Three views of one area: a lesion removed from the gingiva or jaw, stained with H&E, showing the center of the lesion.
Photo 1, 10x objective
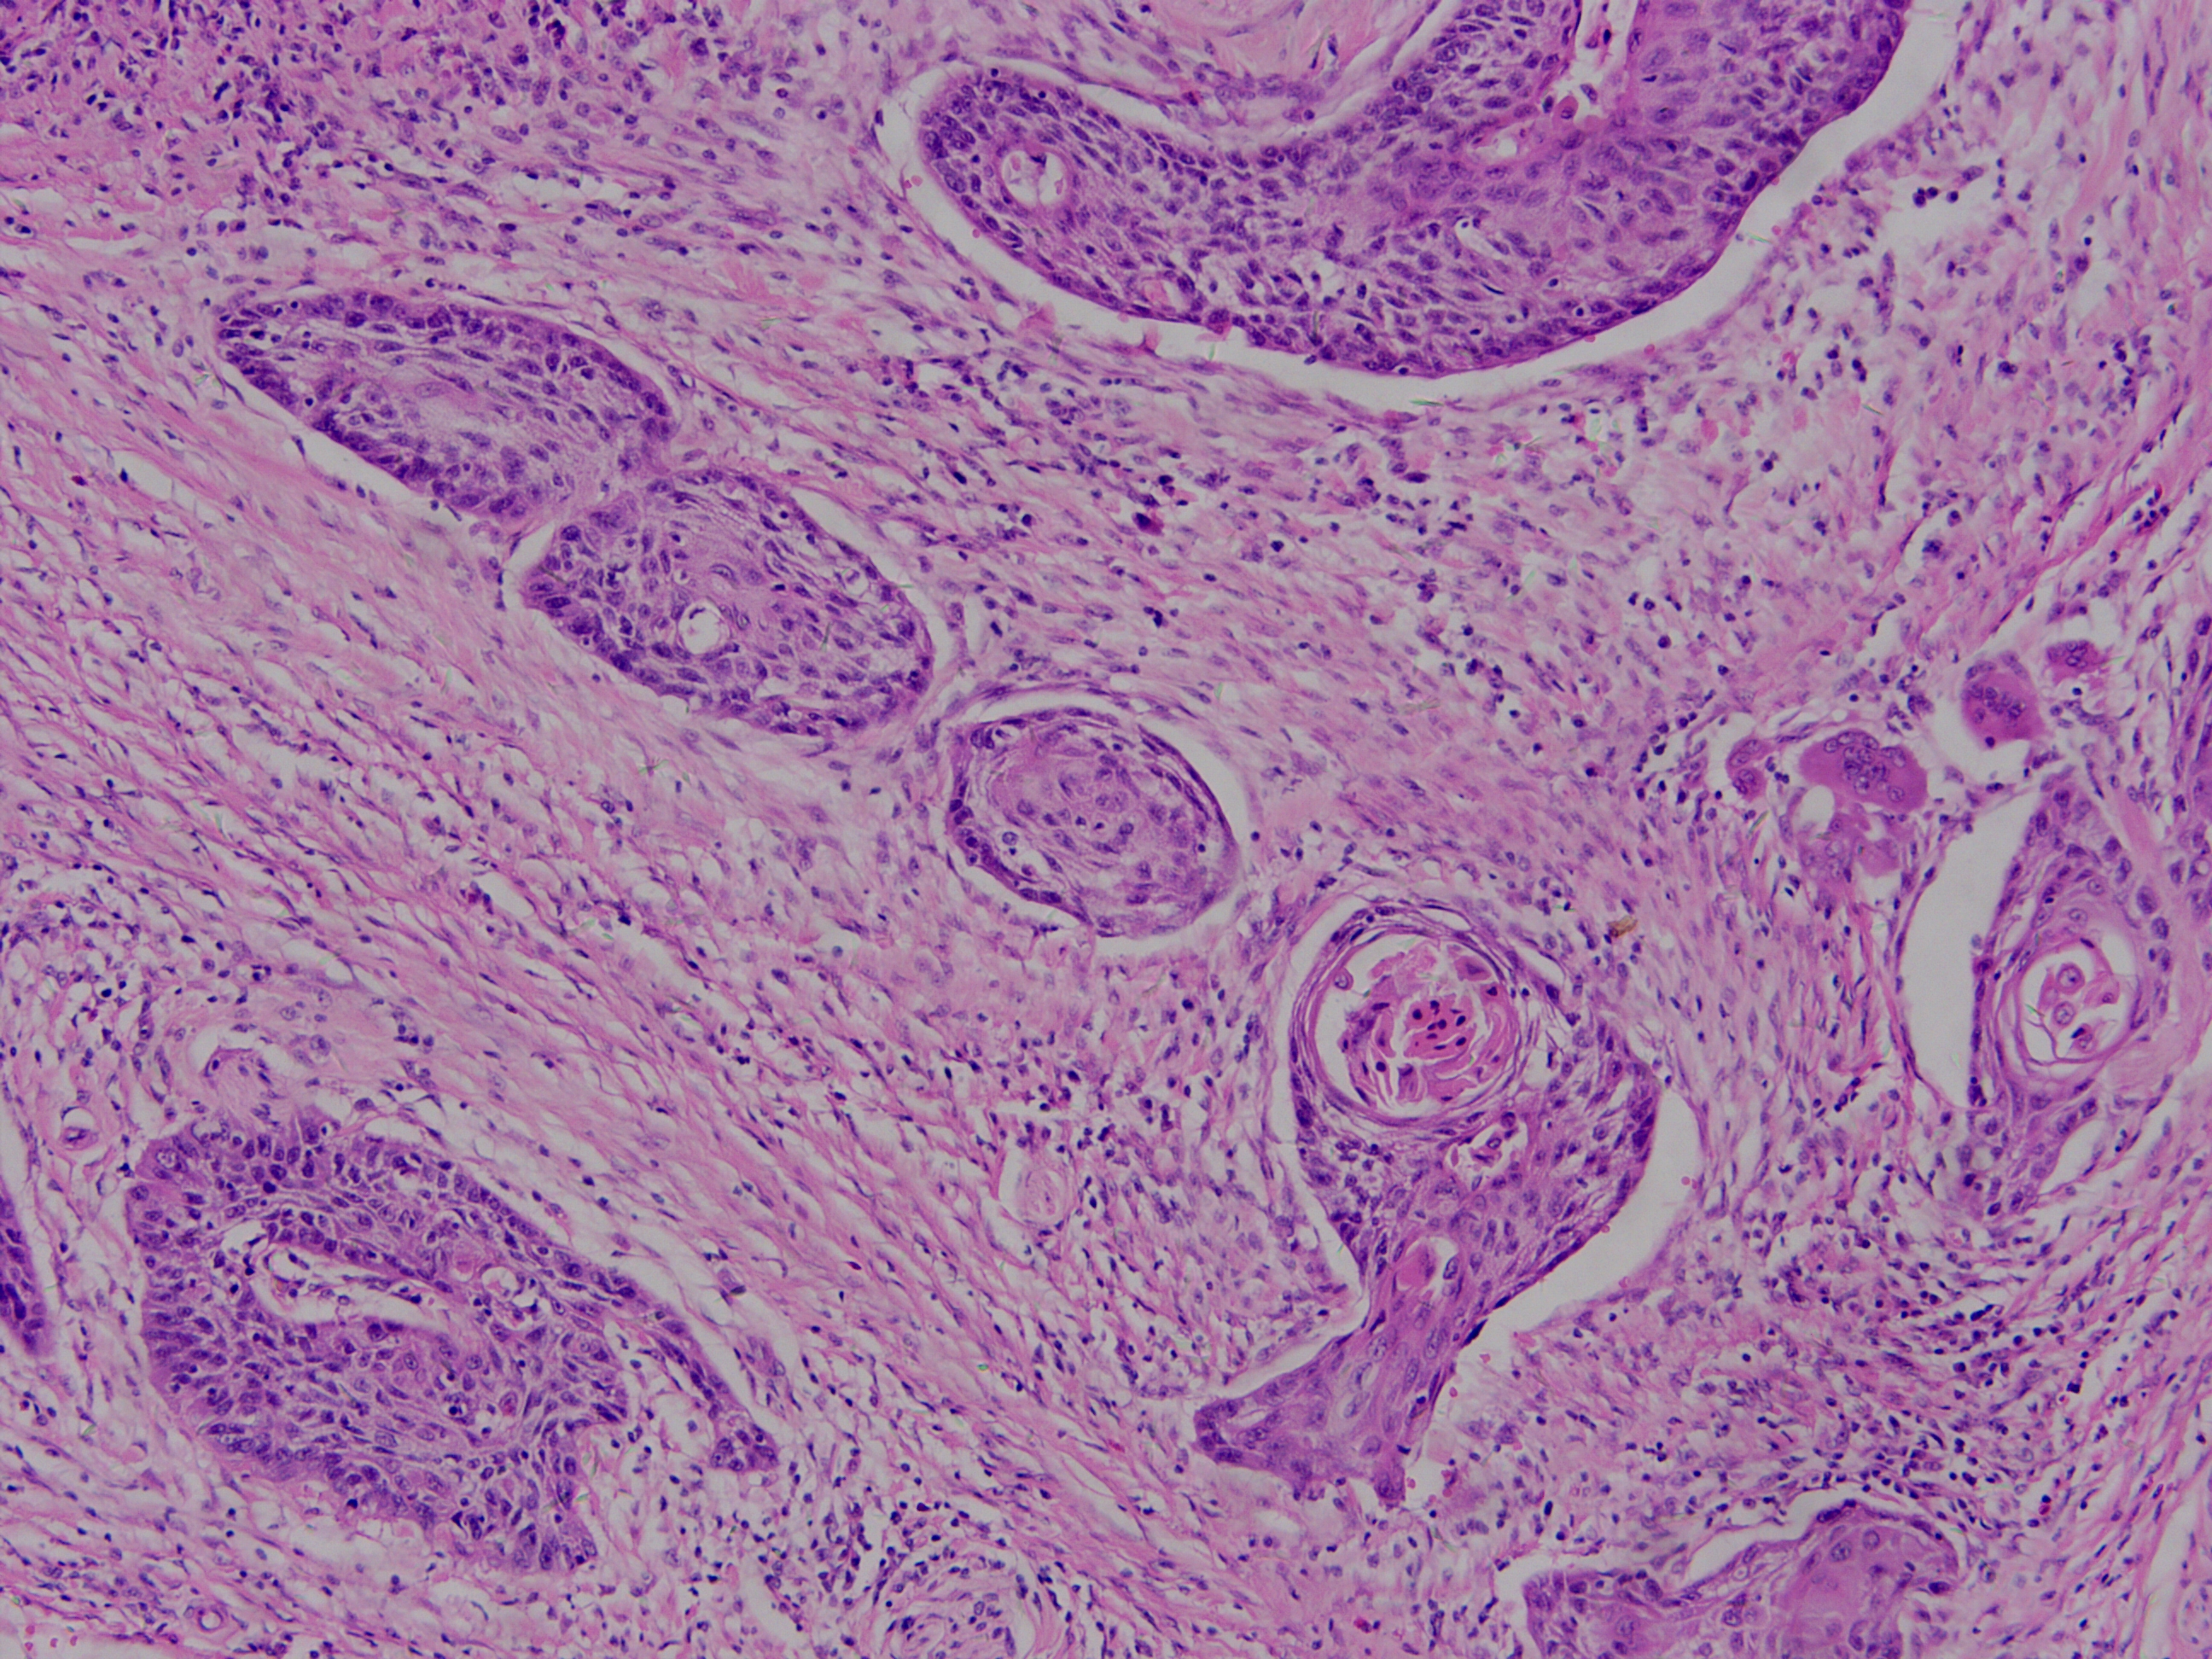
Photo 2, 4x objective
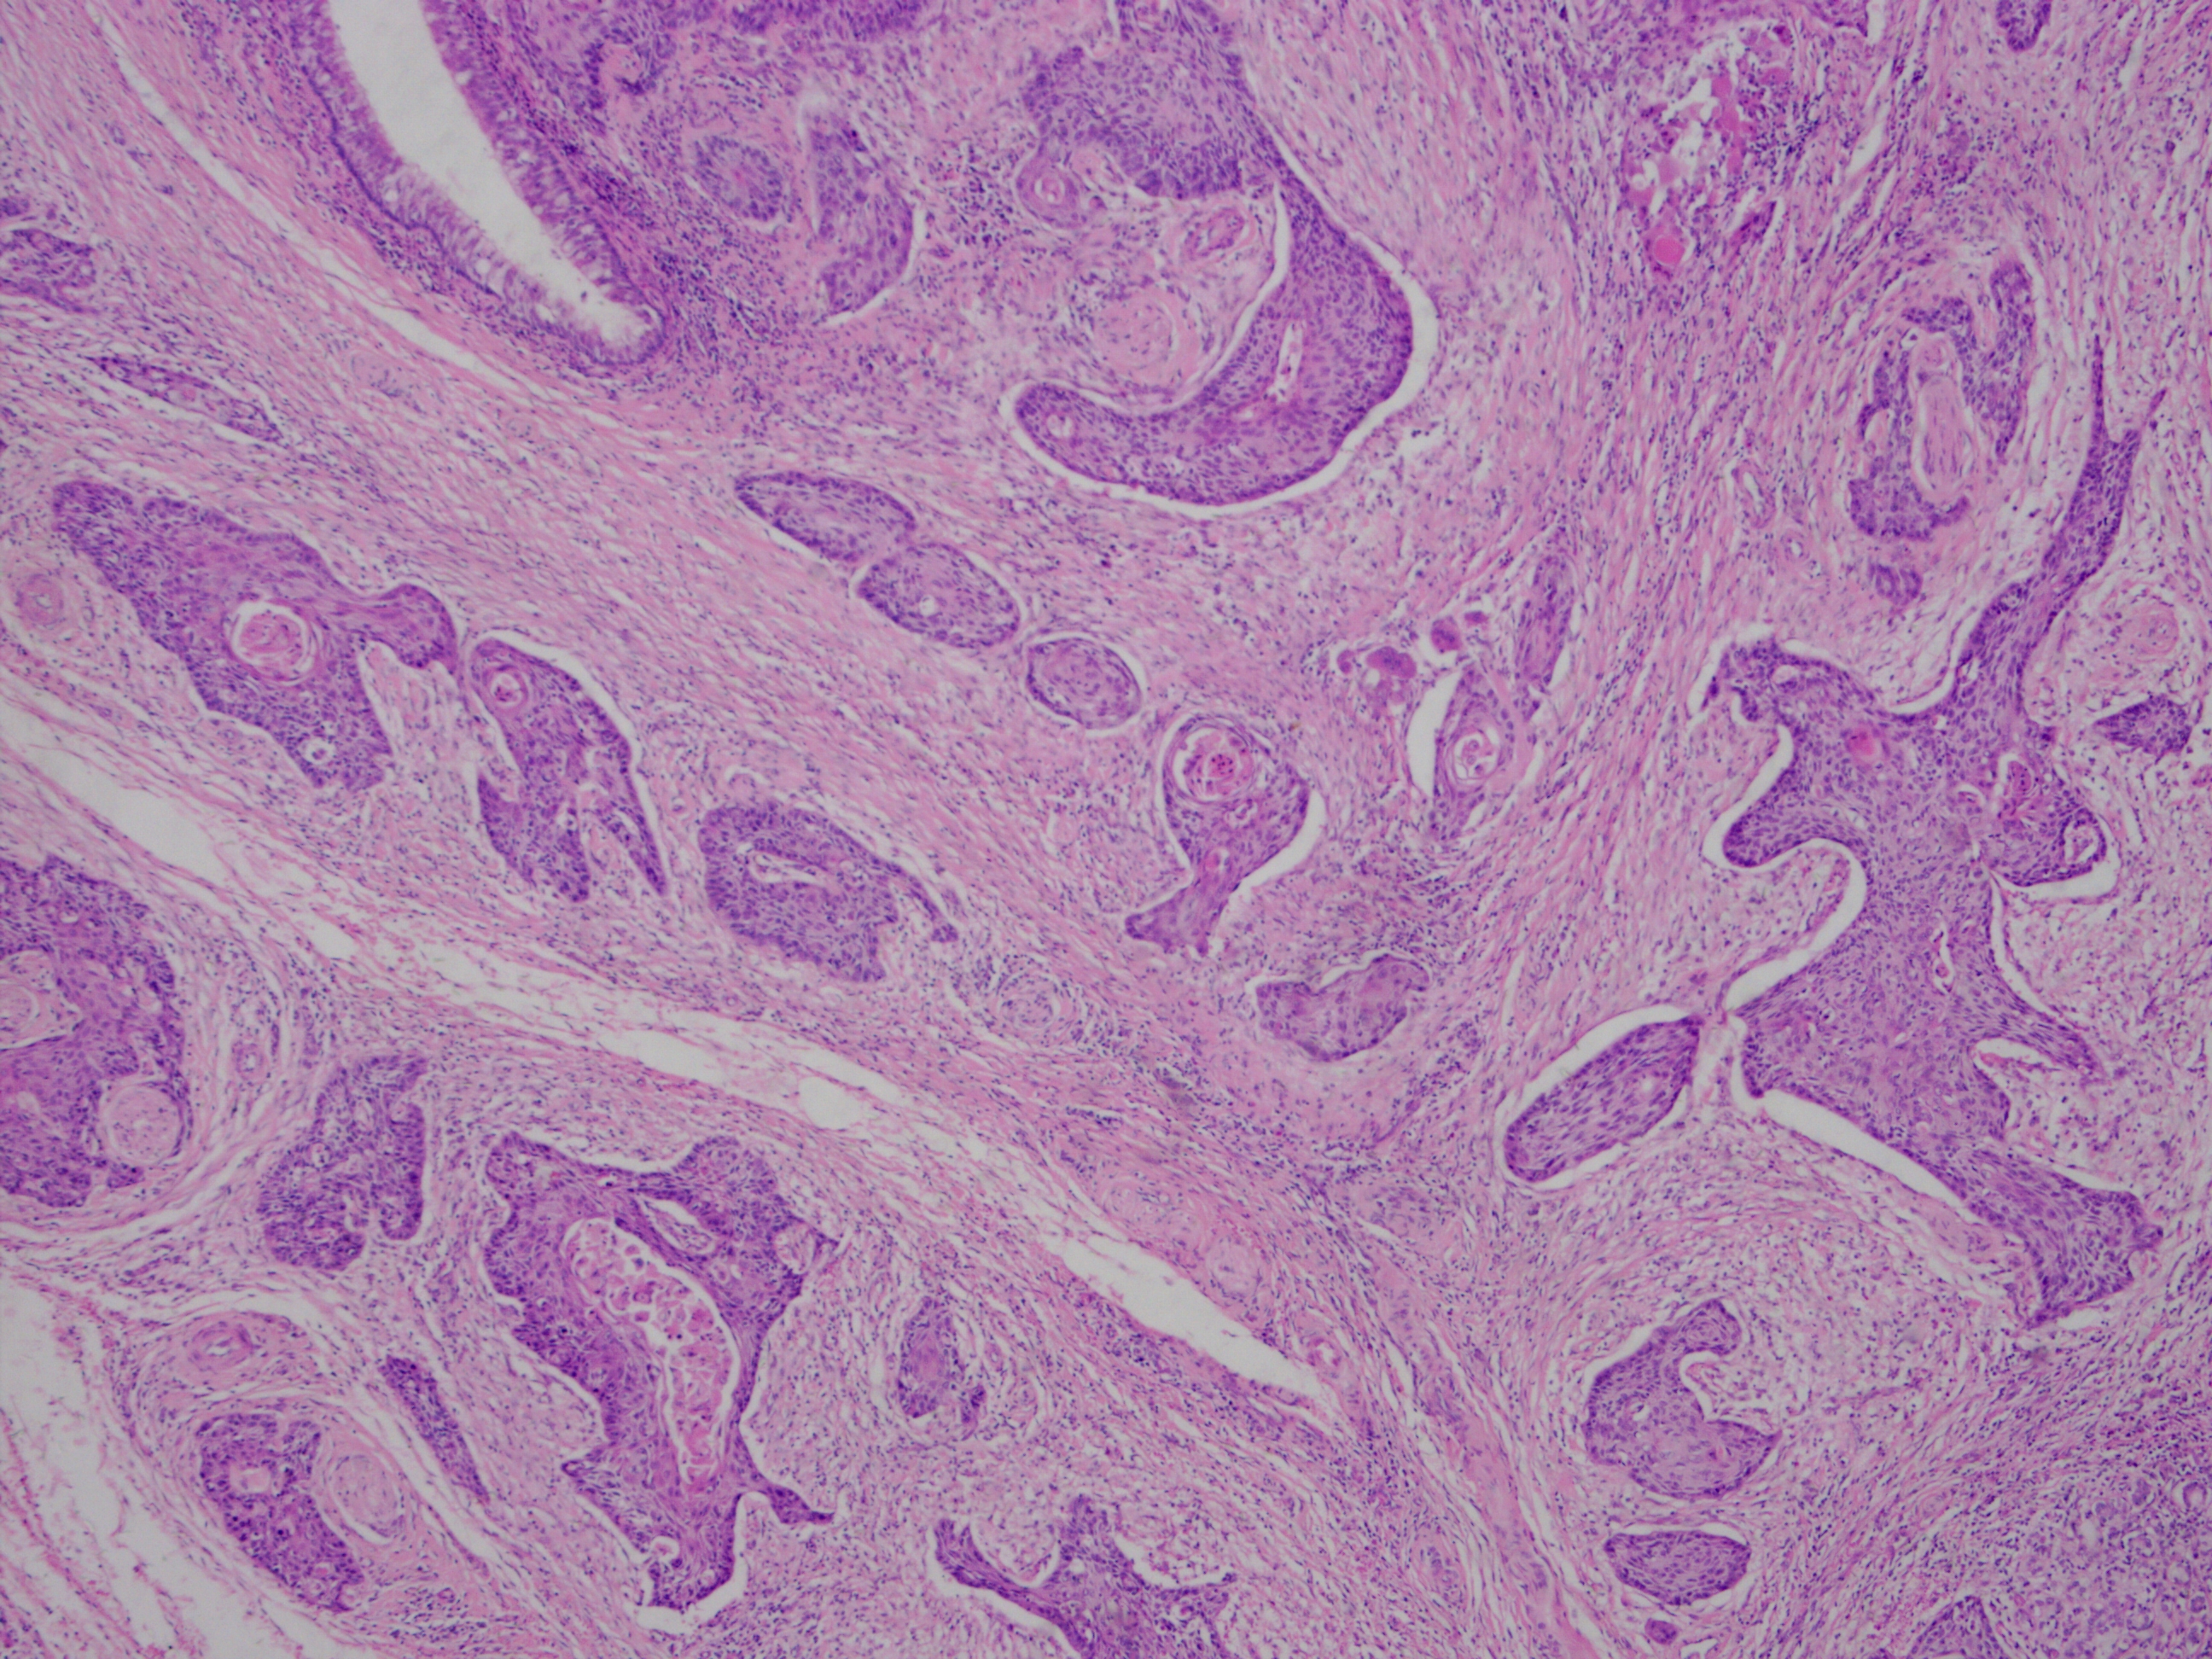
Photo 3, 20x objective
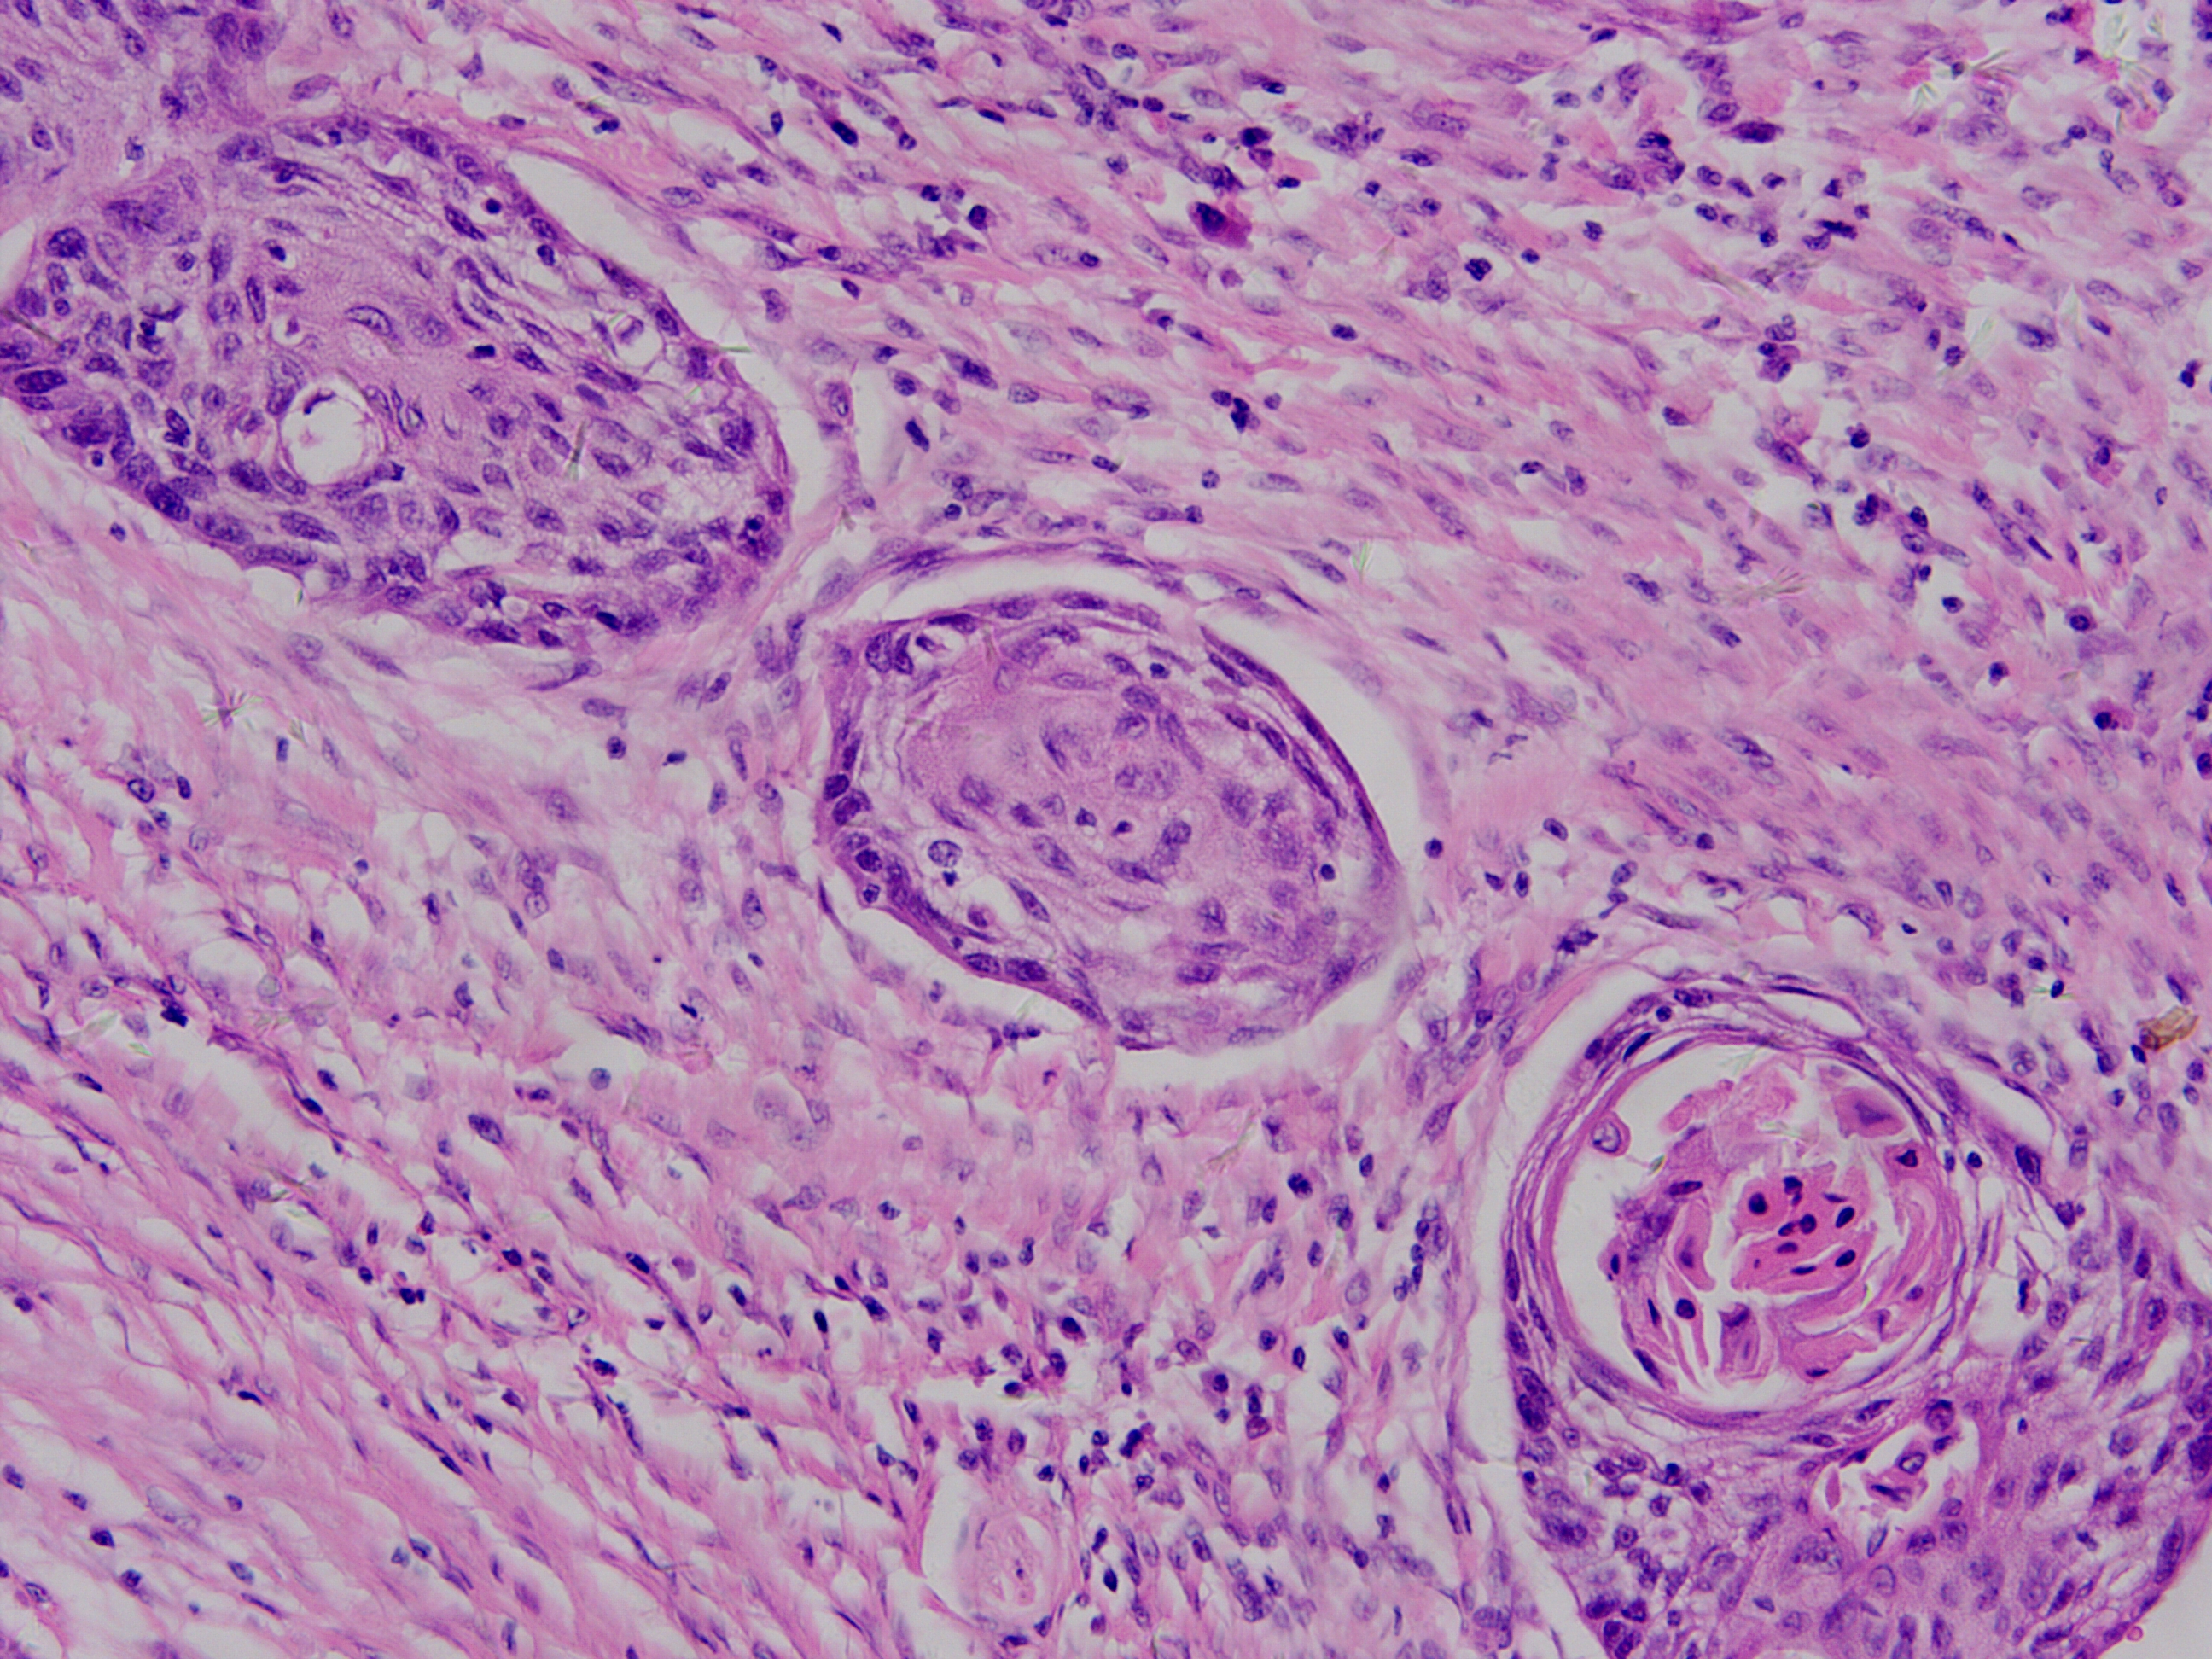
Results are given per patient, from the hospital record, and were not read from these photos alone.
The recorded diagnosis is moderately differentiated squamous cell carcinoma of the gingiva or jaw. The record does not list vascular invasion, perineural invasion (PNI) or metastasis to head and neck lymph nodes. The surgical margin was recorded as clear of tumor.